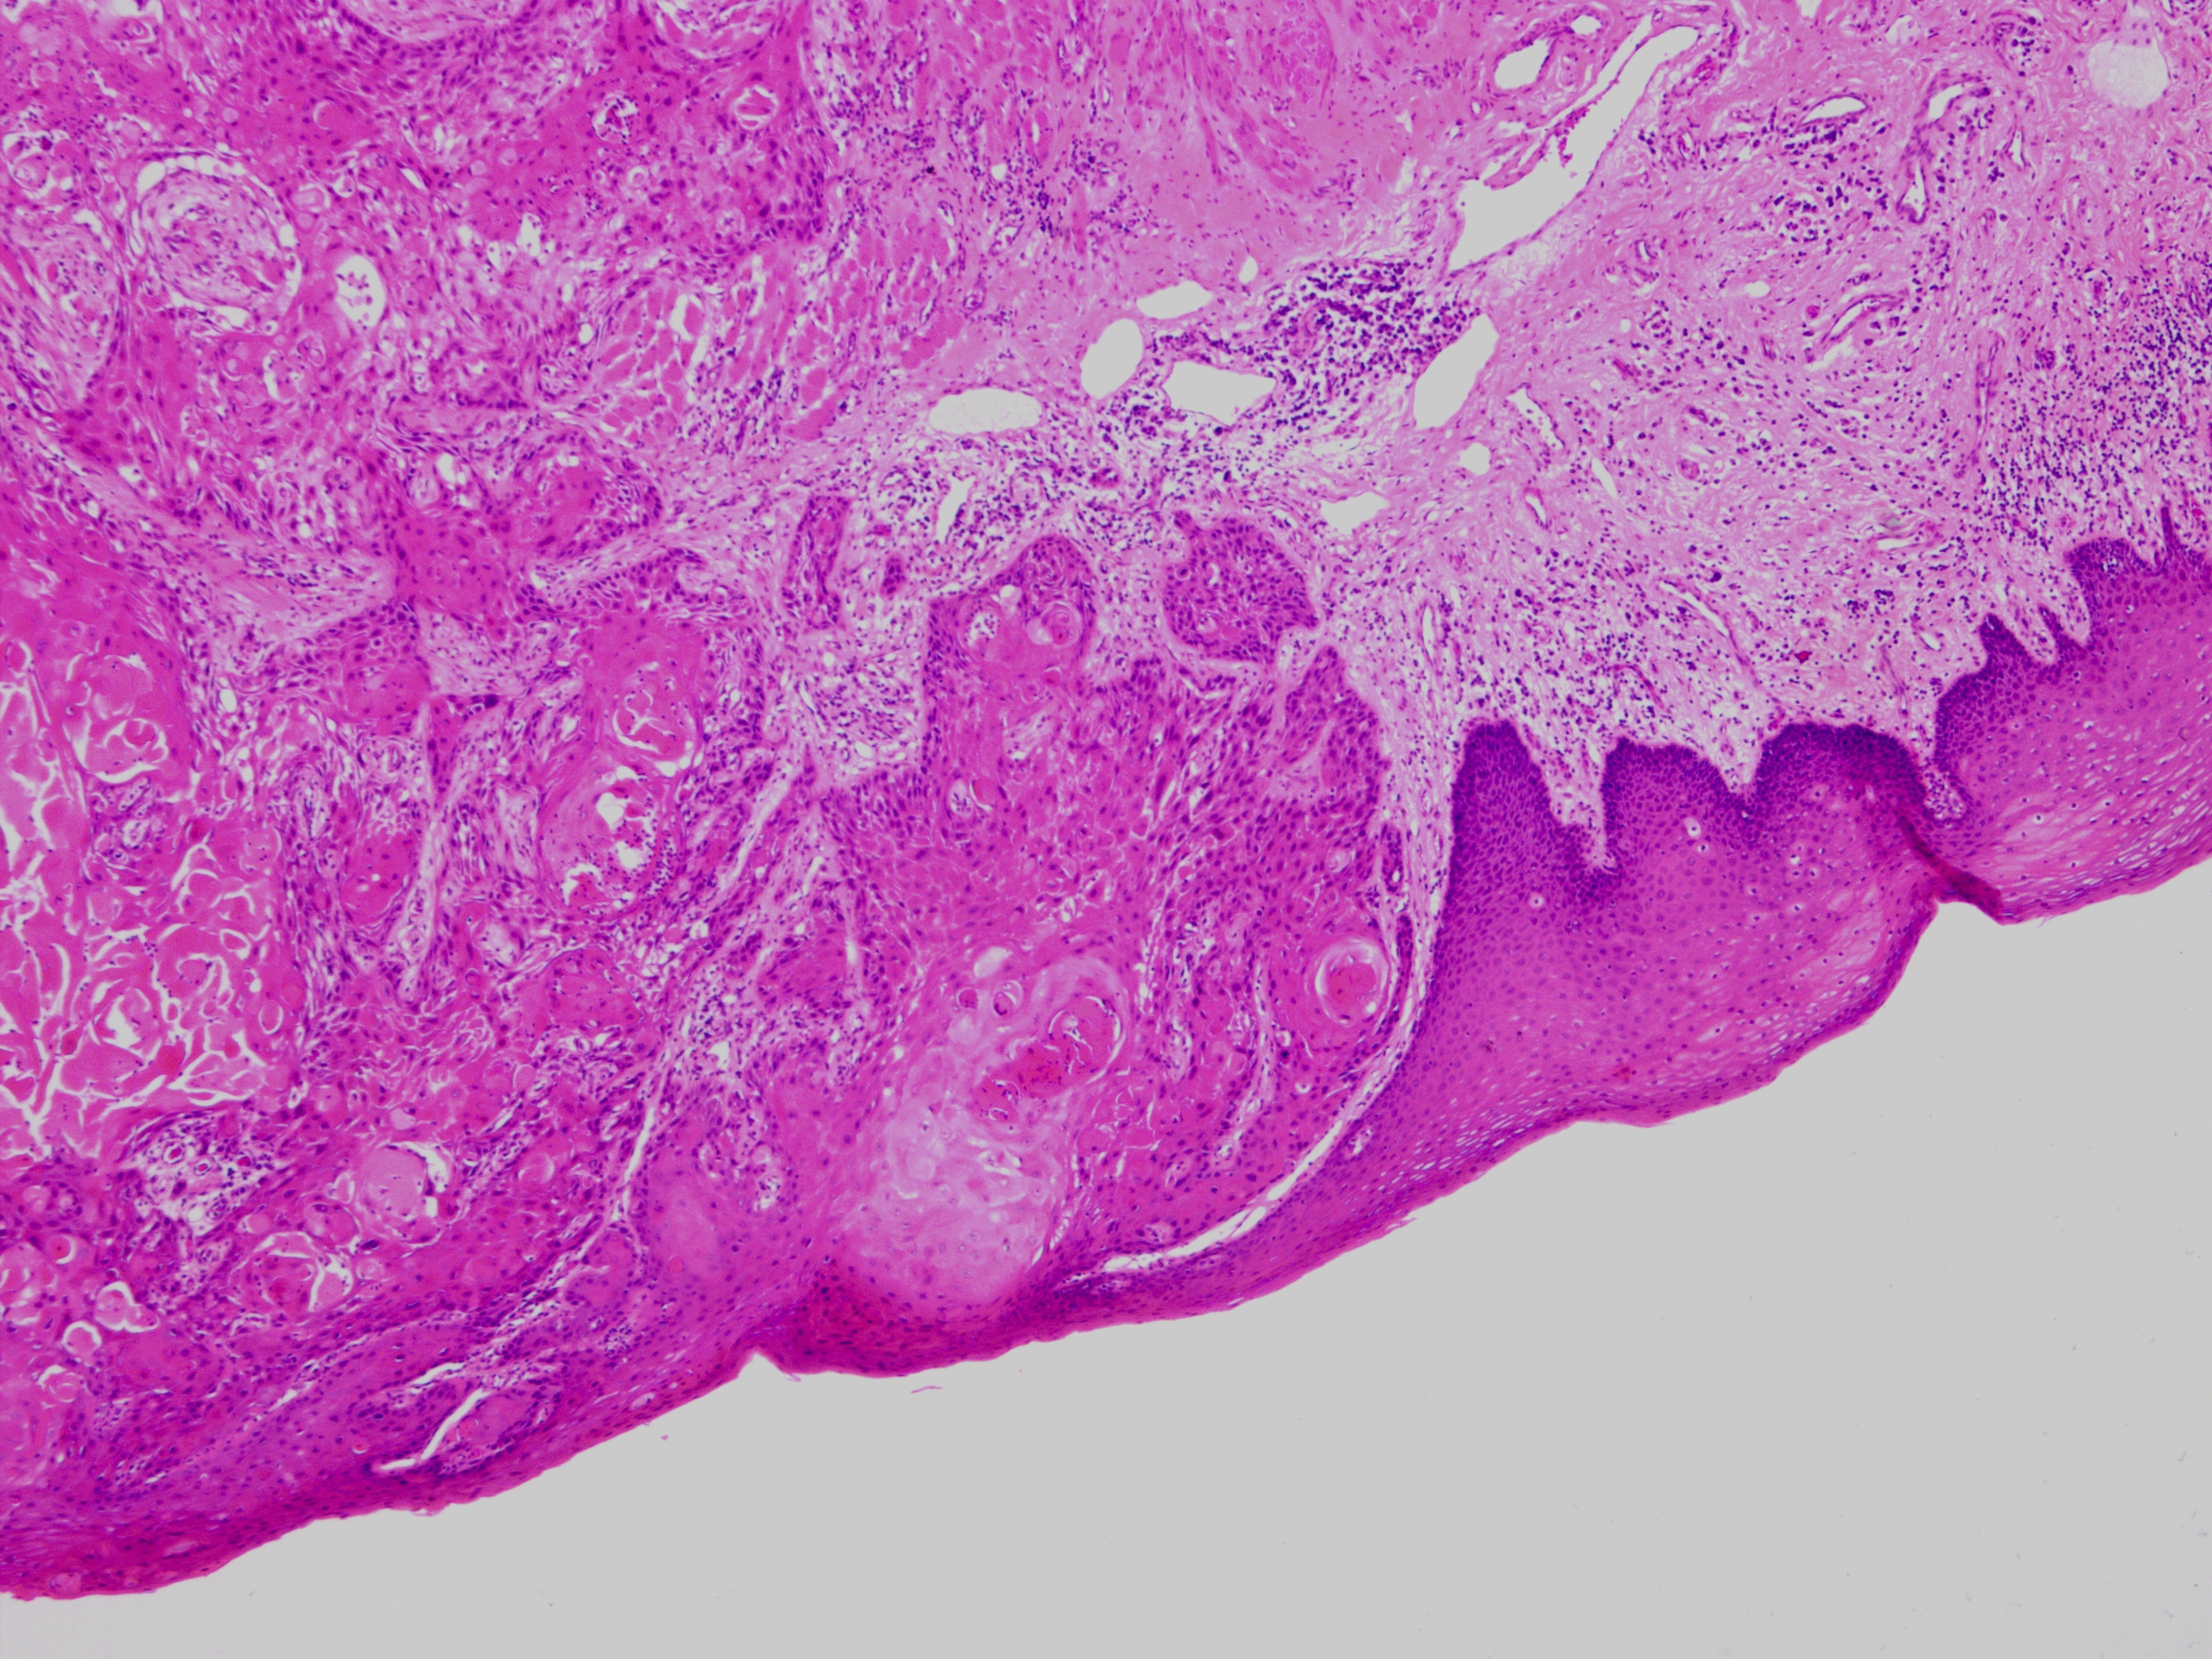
View 1: original magnification x40.
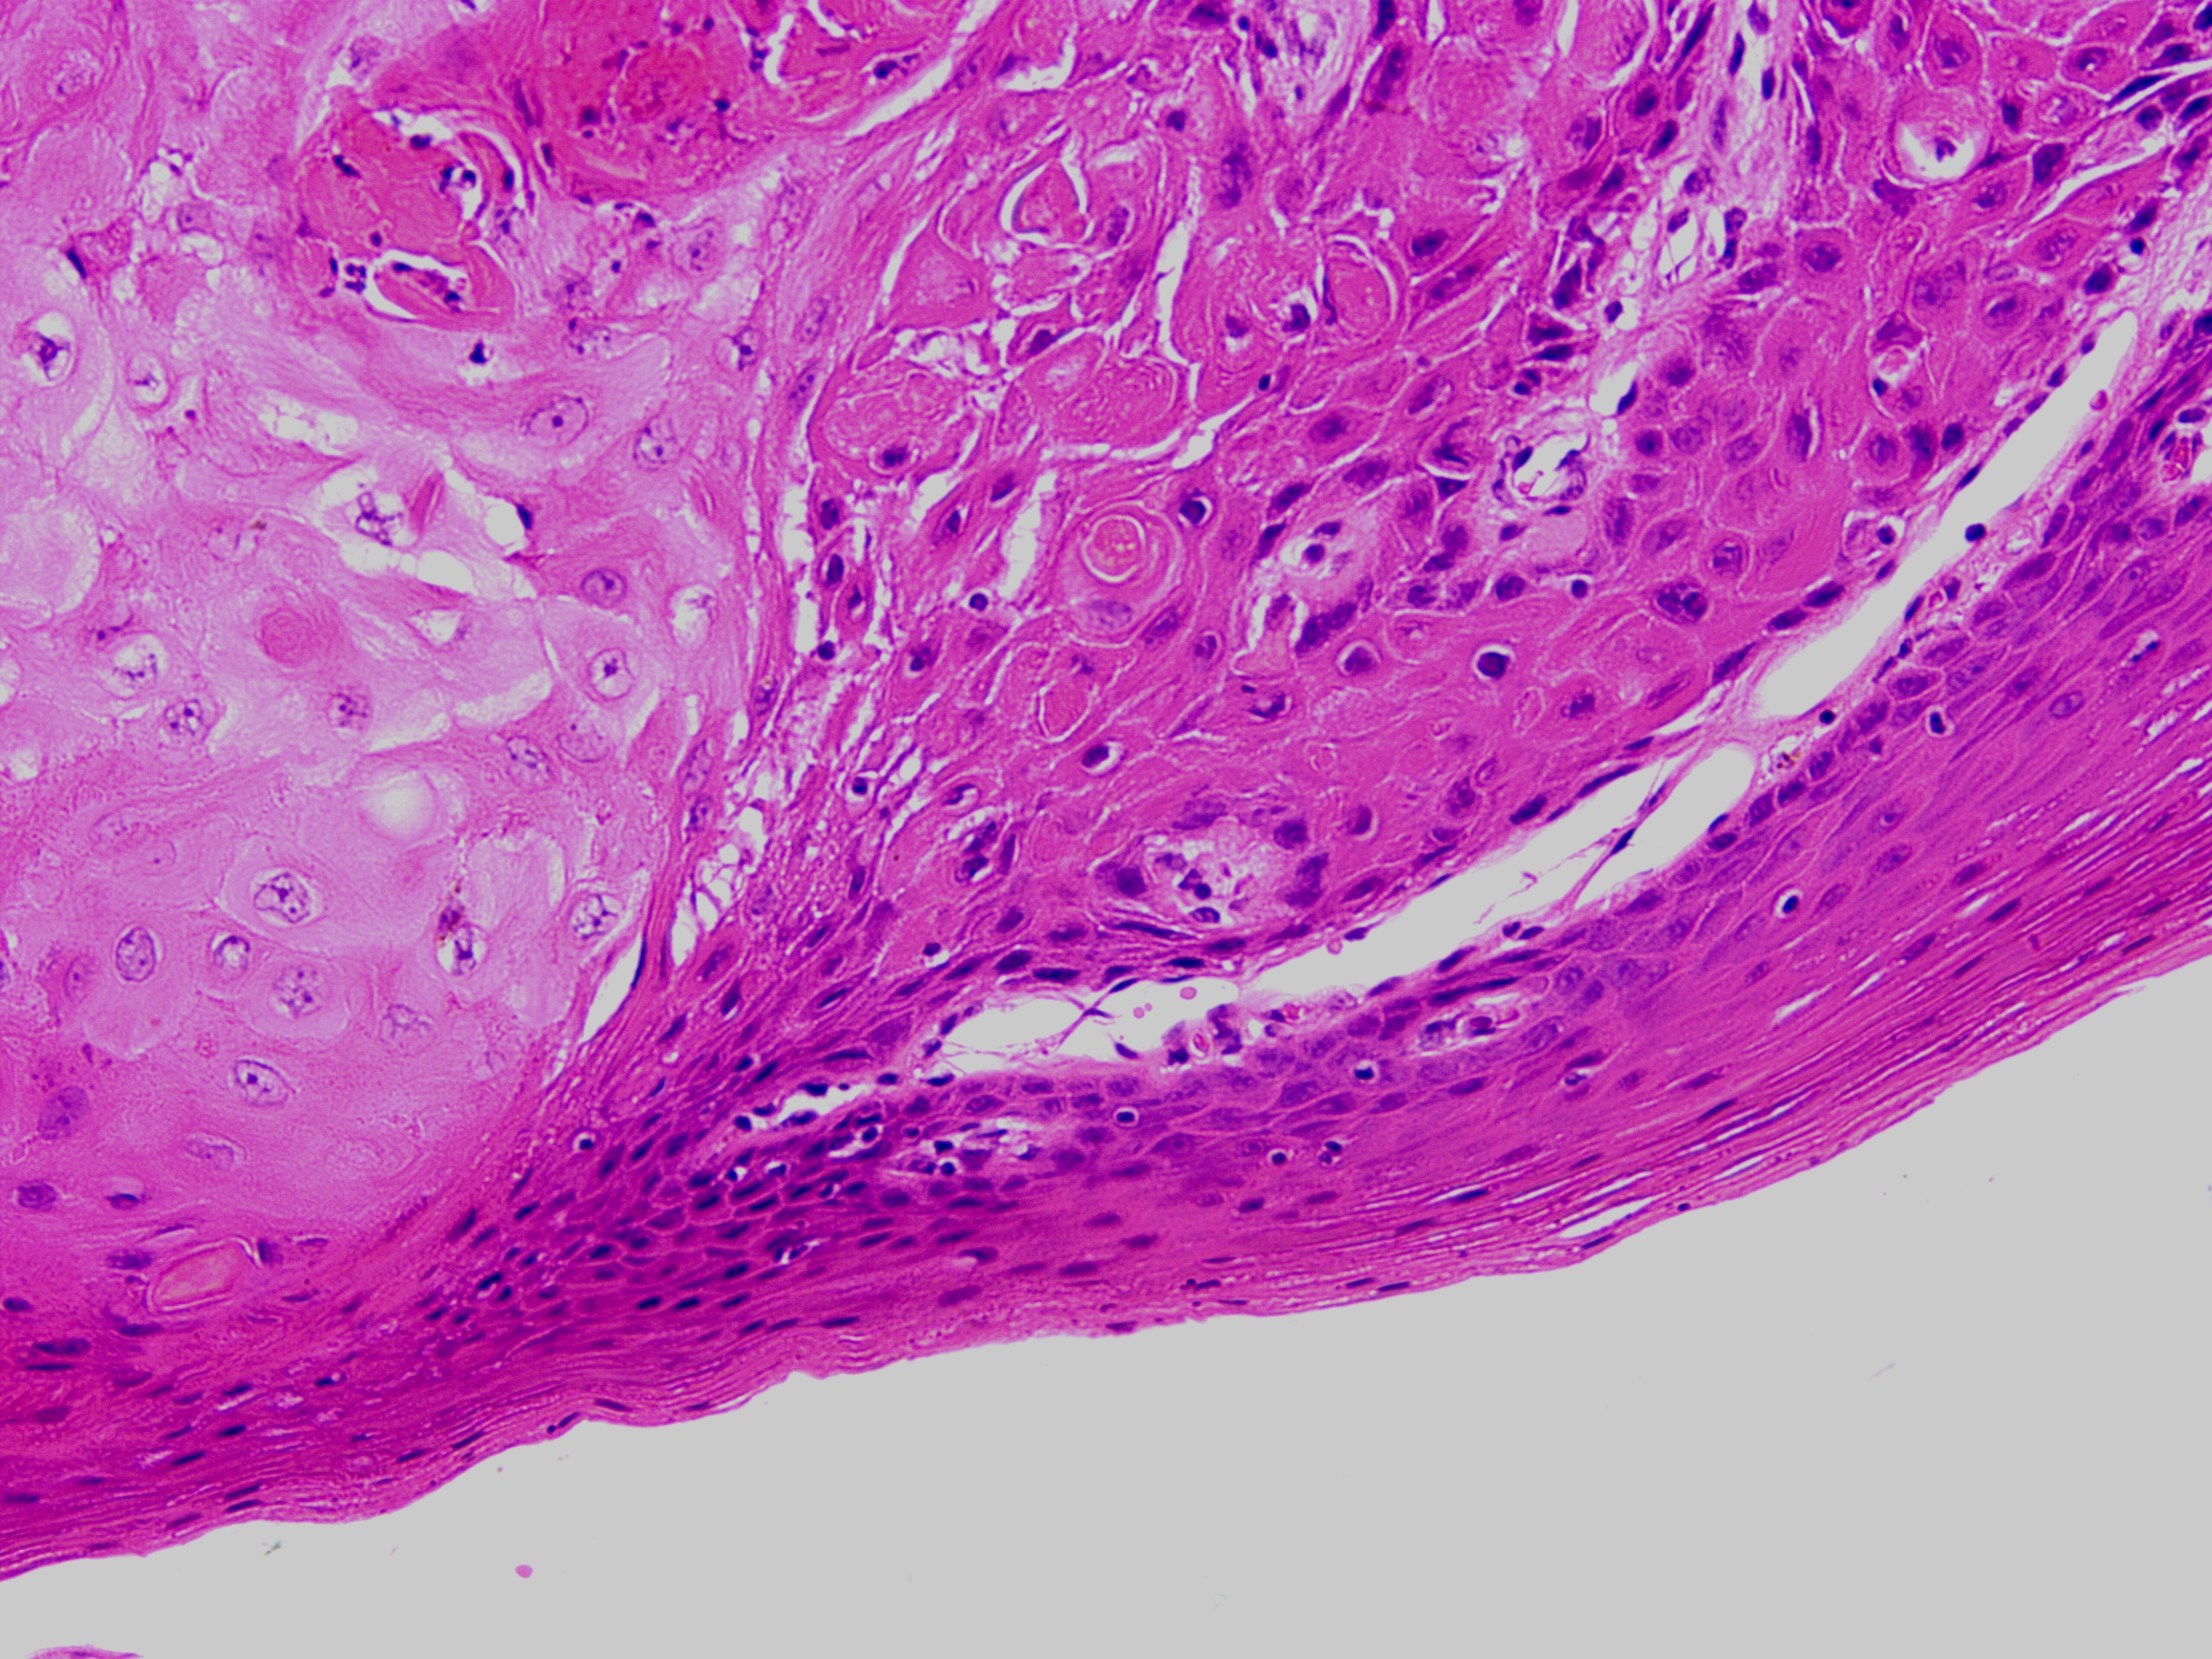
View 2: original magnification x200.
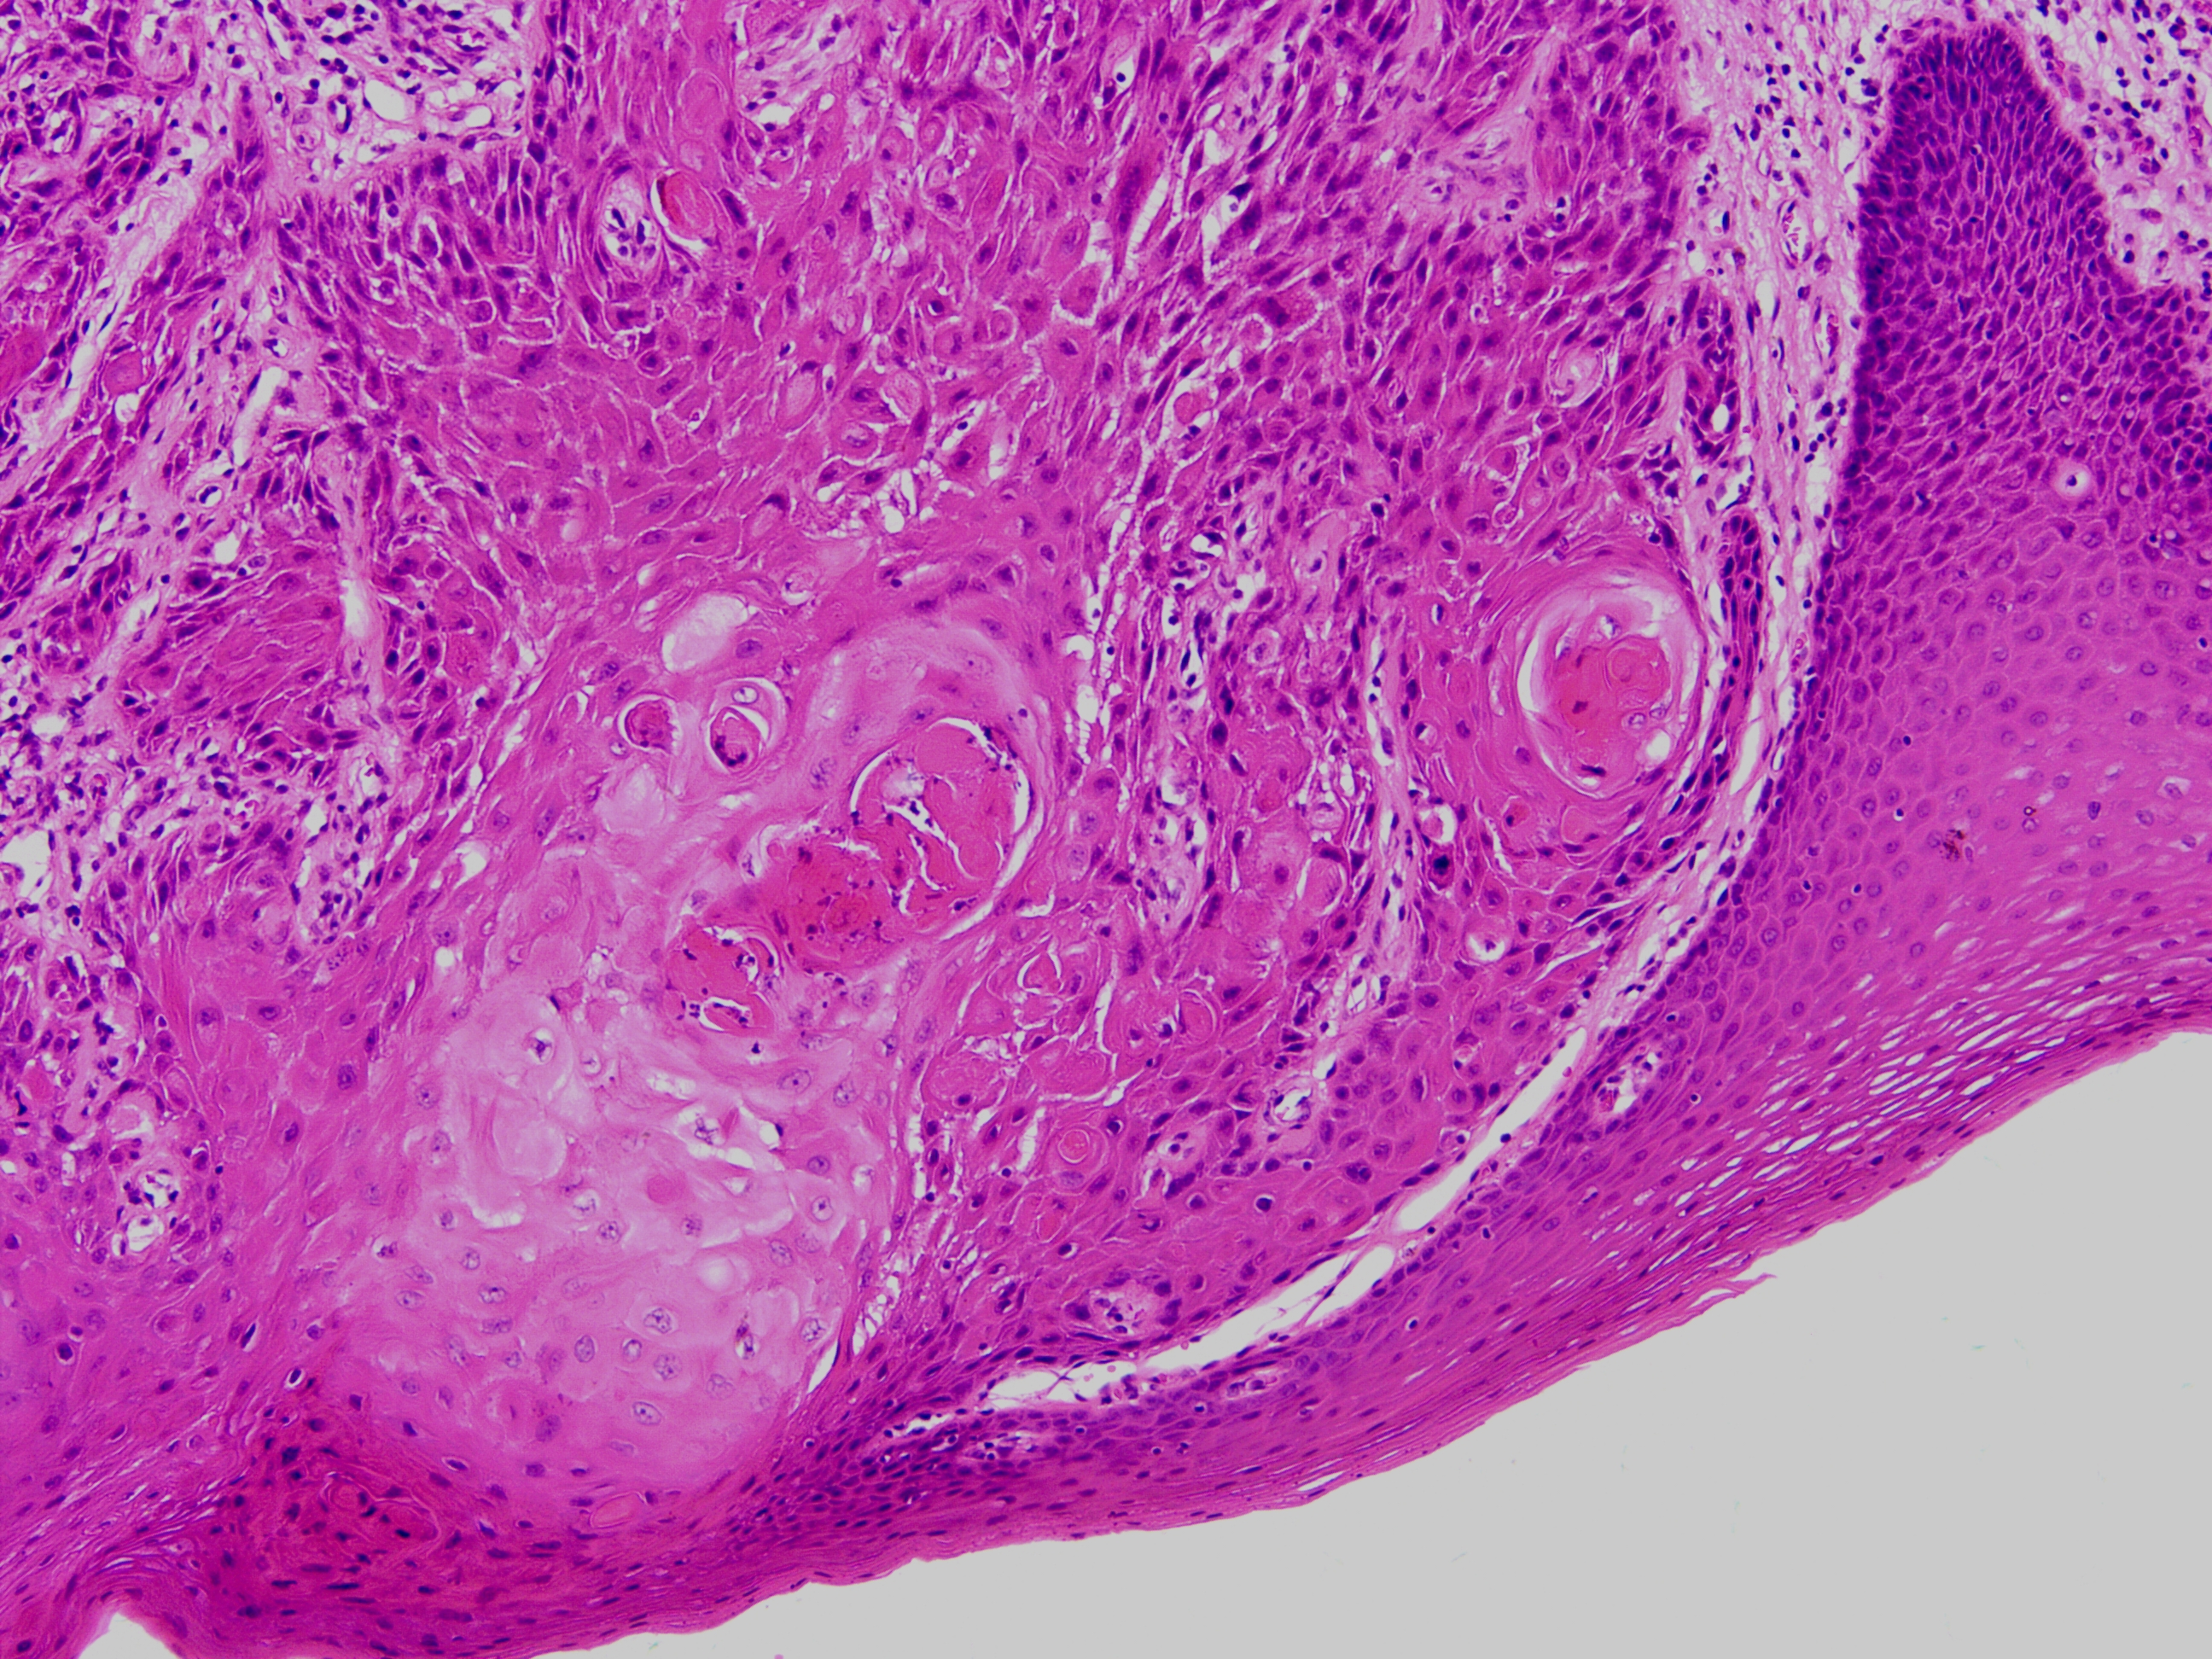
View 3: original magnification x100.
Hematoxylin and eosin section from the tongue, with the lesion photographed through the microscope.
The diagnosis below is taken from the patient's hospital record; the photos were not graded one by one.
The recorded diagnosis is squamous cell carcinoma (SCC), well differentiated.